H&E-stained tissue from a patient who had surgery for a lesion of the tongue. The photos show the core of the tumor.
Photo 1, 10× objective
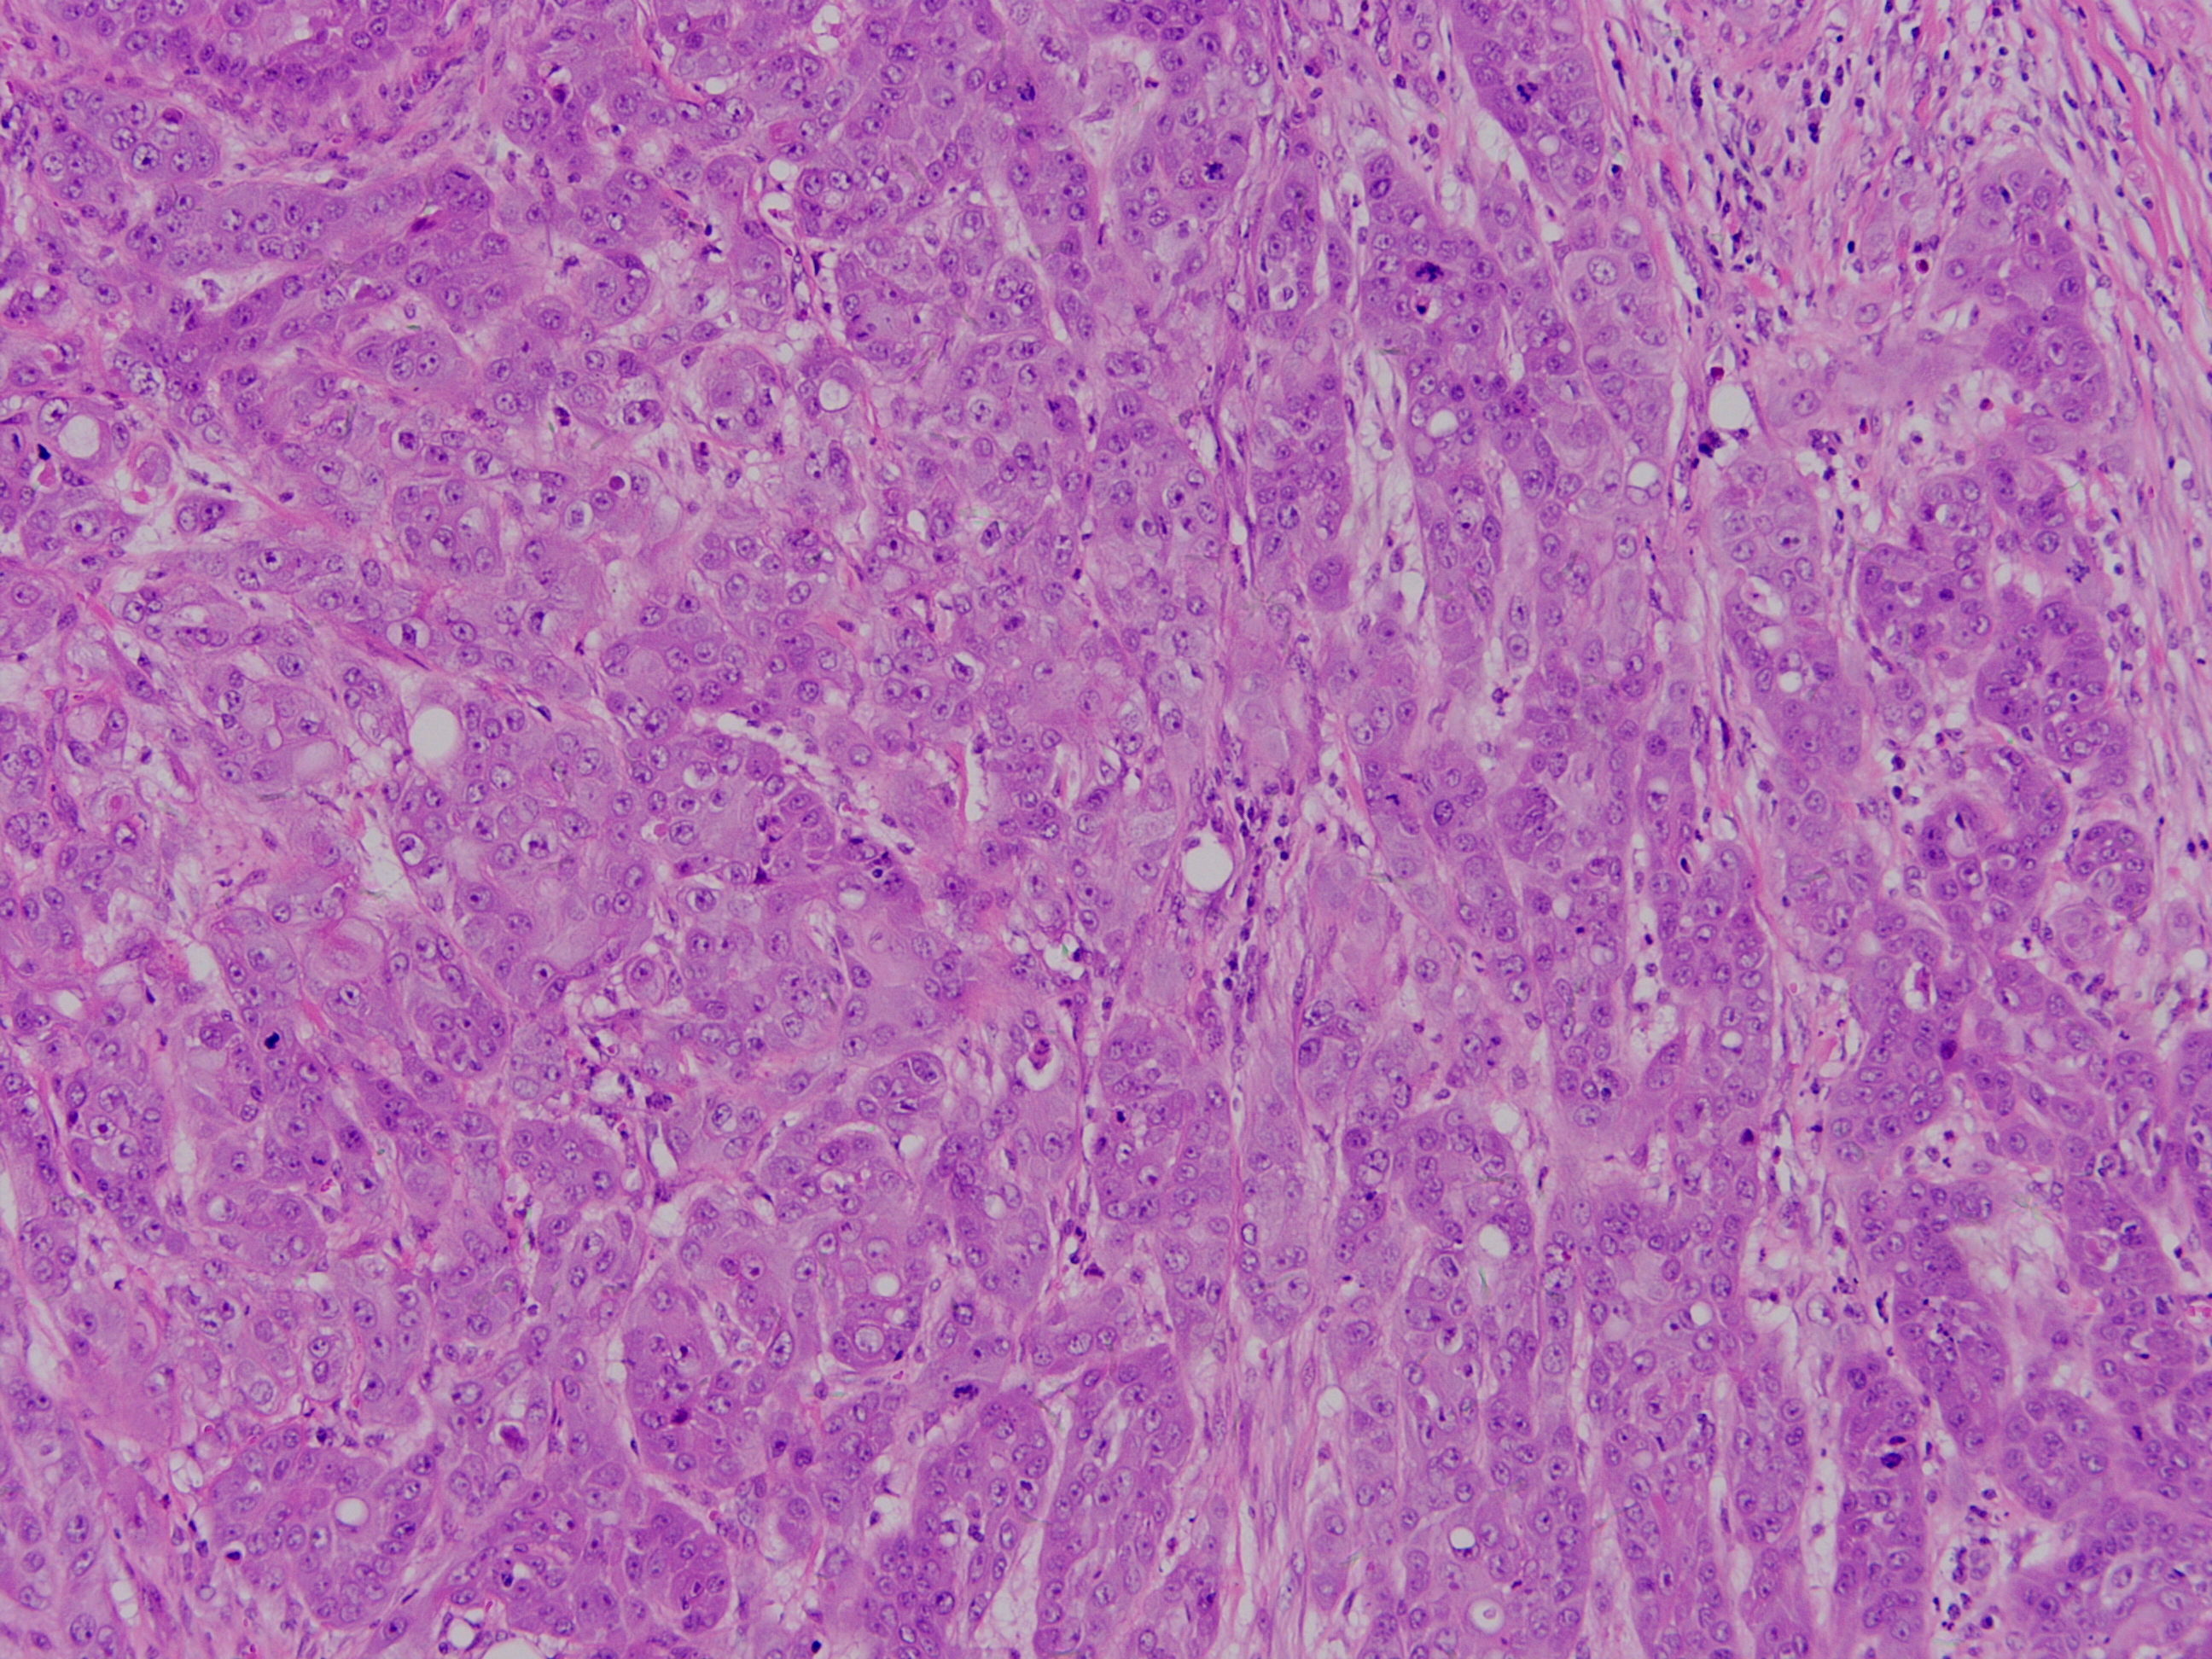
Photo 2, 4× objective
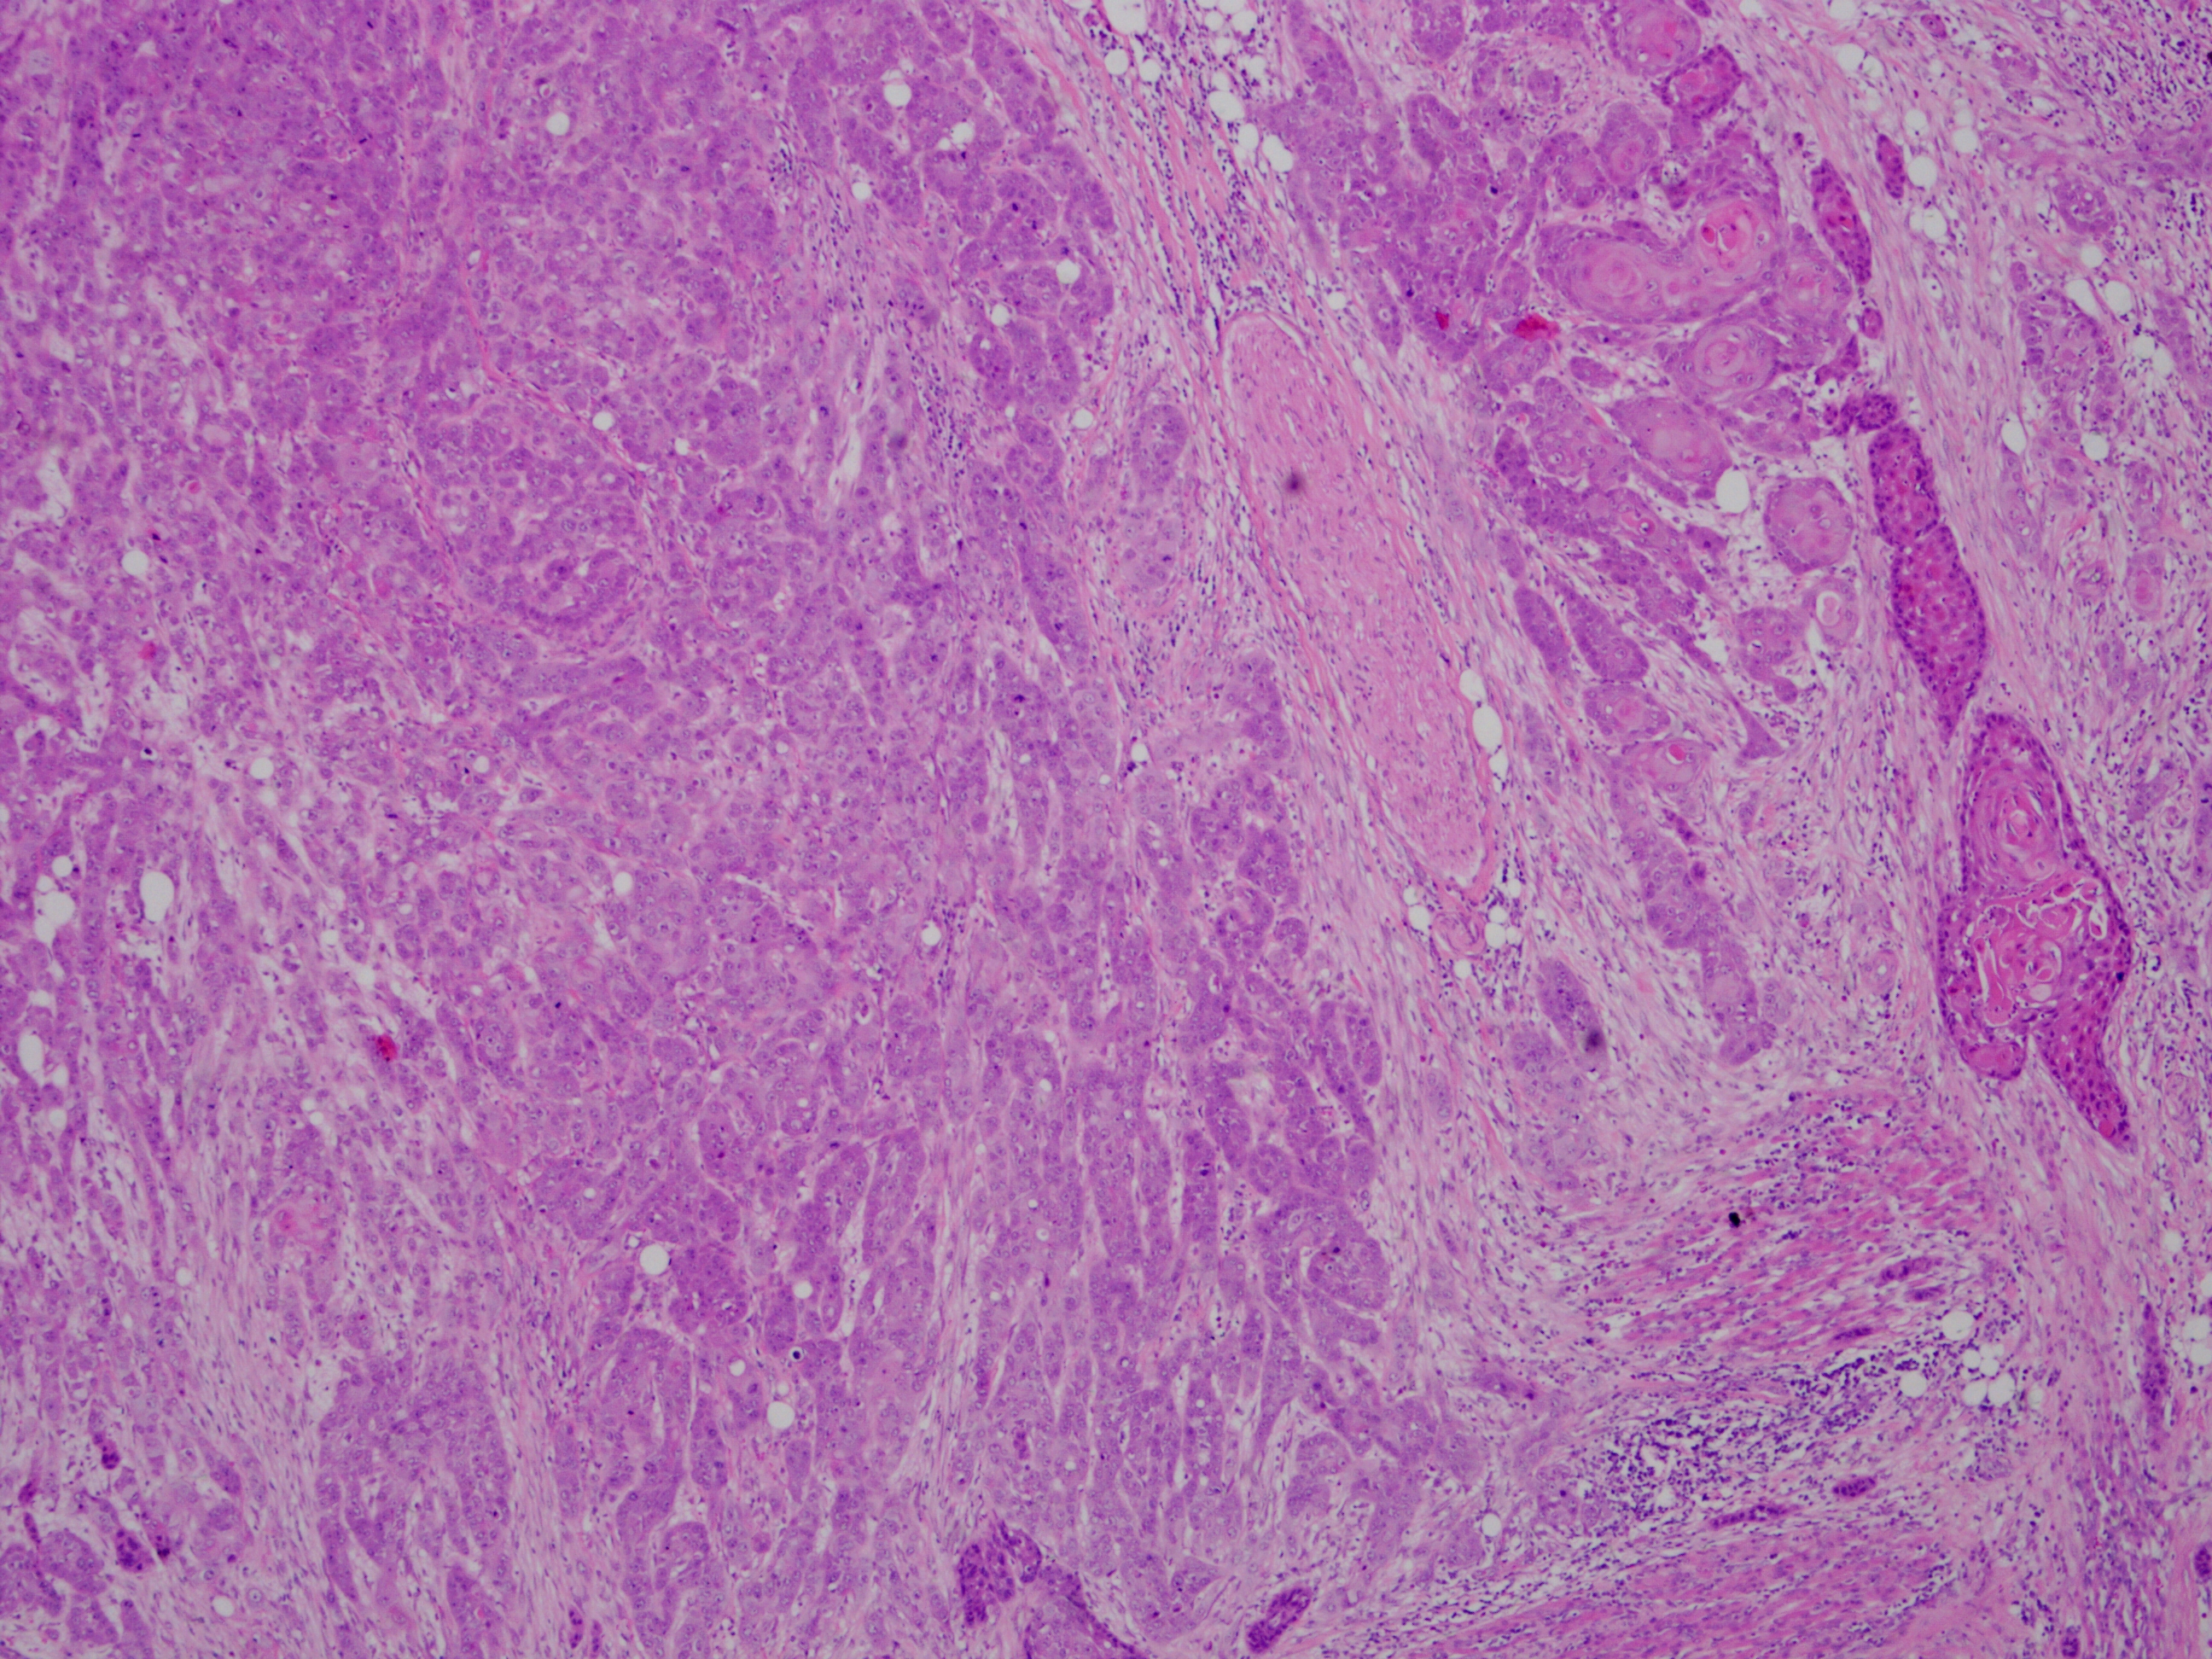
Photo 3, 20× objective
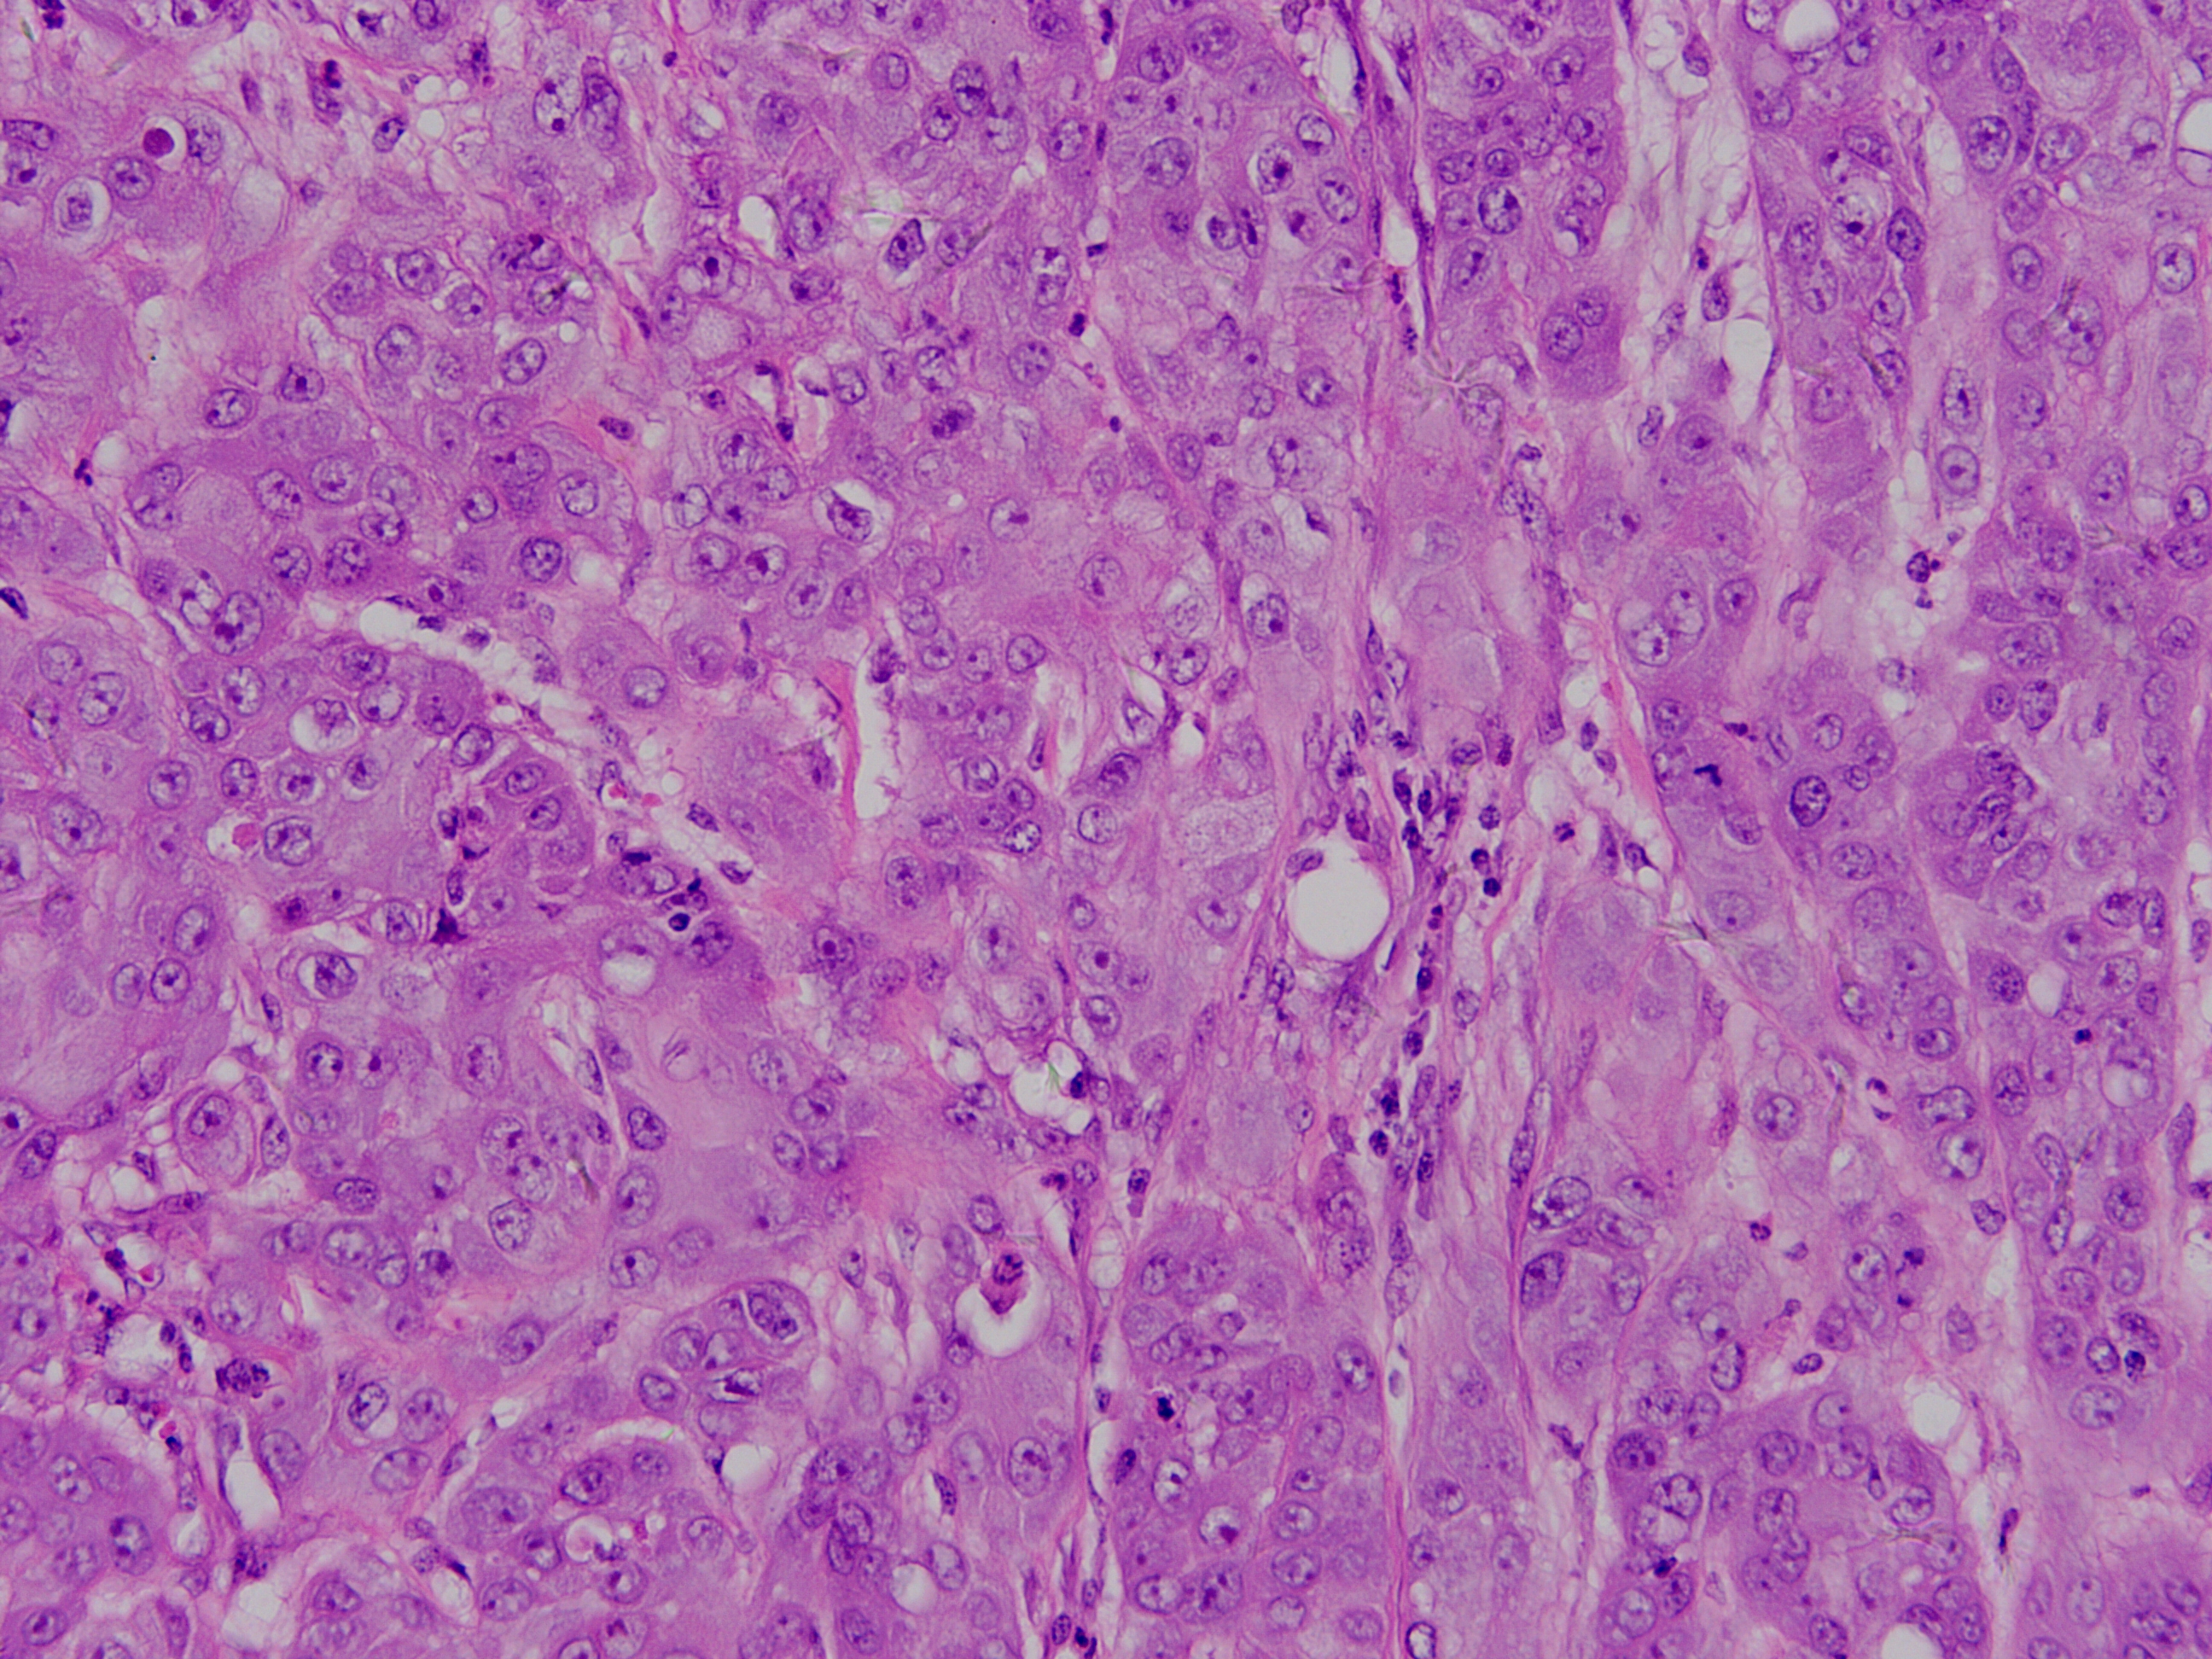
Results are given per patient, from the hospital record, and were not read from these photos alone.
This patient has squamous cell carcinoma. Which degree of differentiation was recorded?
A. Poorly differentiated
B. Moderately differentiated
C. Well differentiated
Moderately differentiated (option B).
The record also documents perineural invasion (PNI) and regional lymph node metastasis. The record does not list vascular invasion. The record gives the surgical margin as negative.